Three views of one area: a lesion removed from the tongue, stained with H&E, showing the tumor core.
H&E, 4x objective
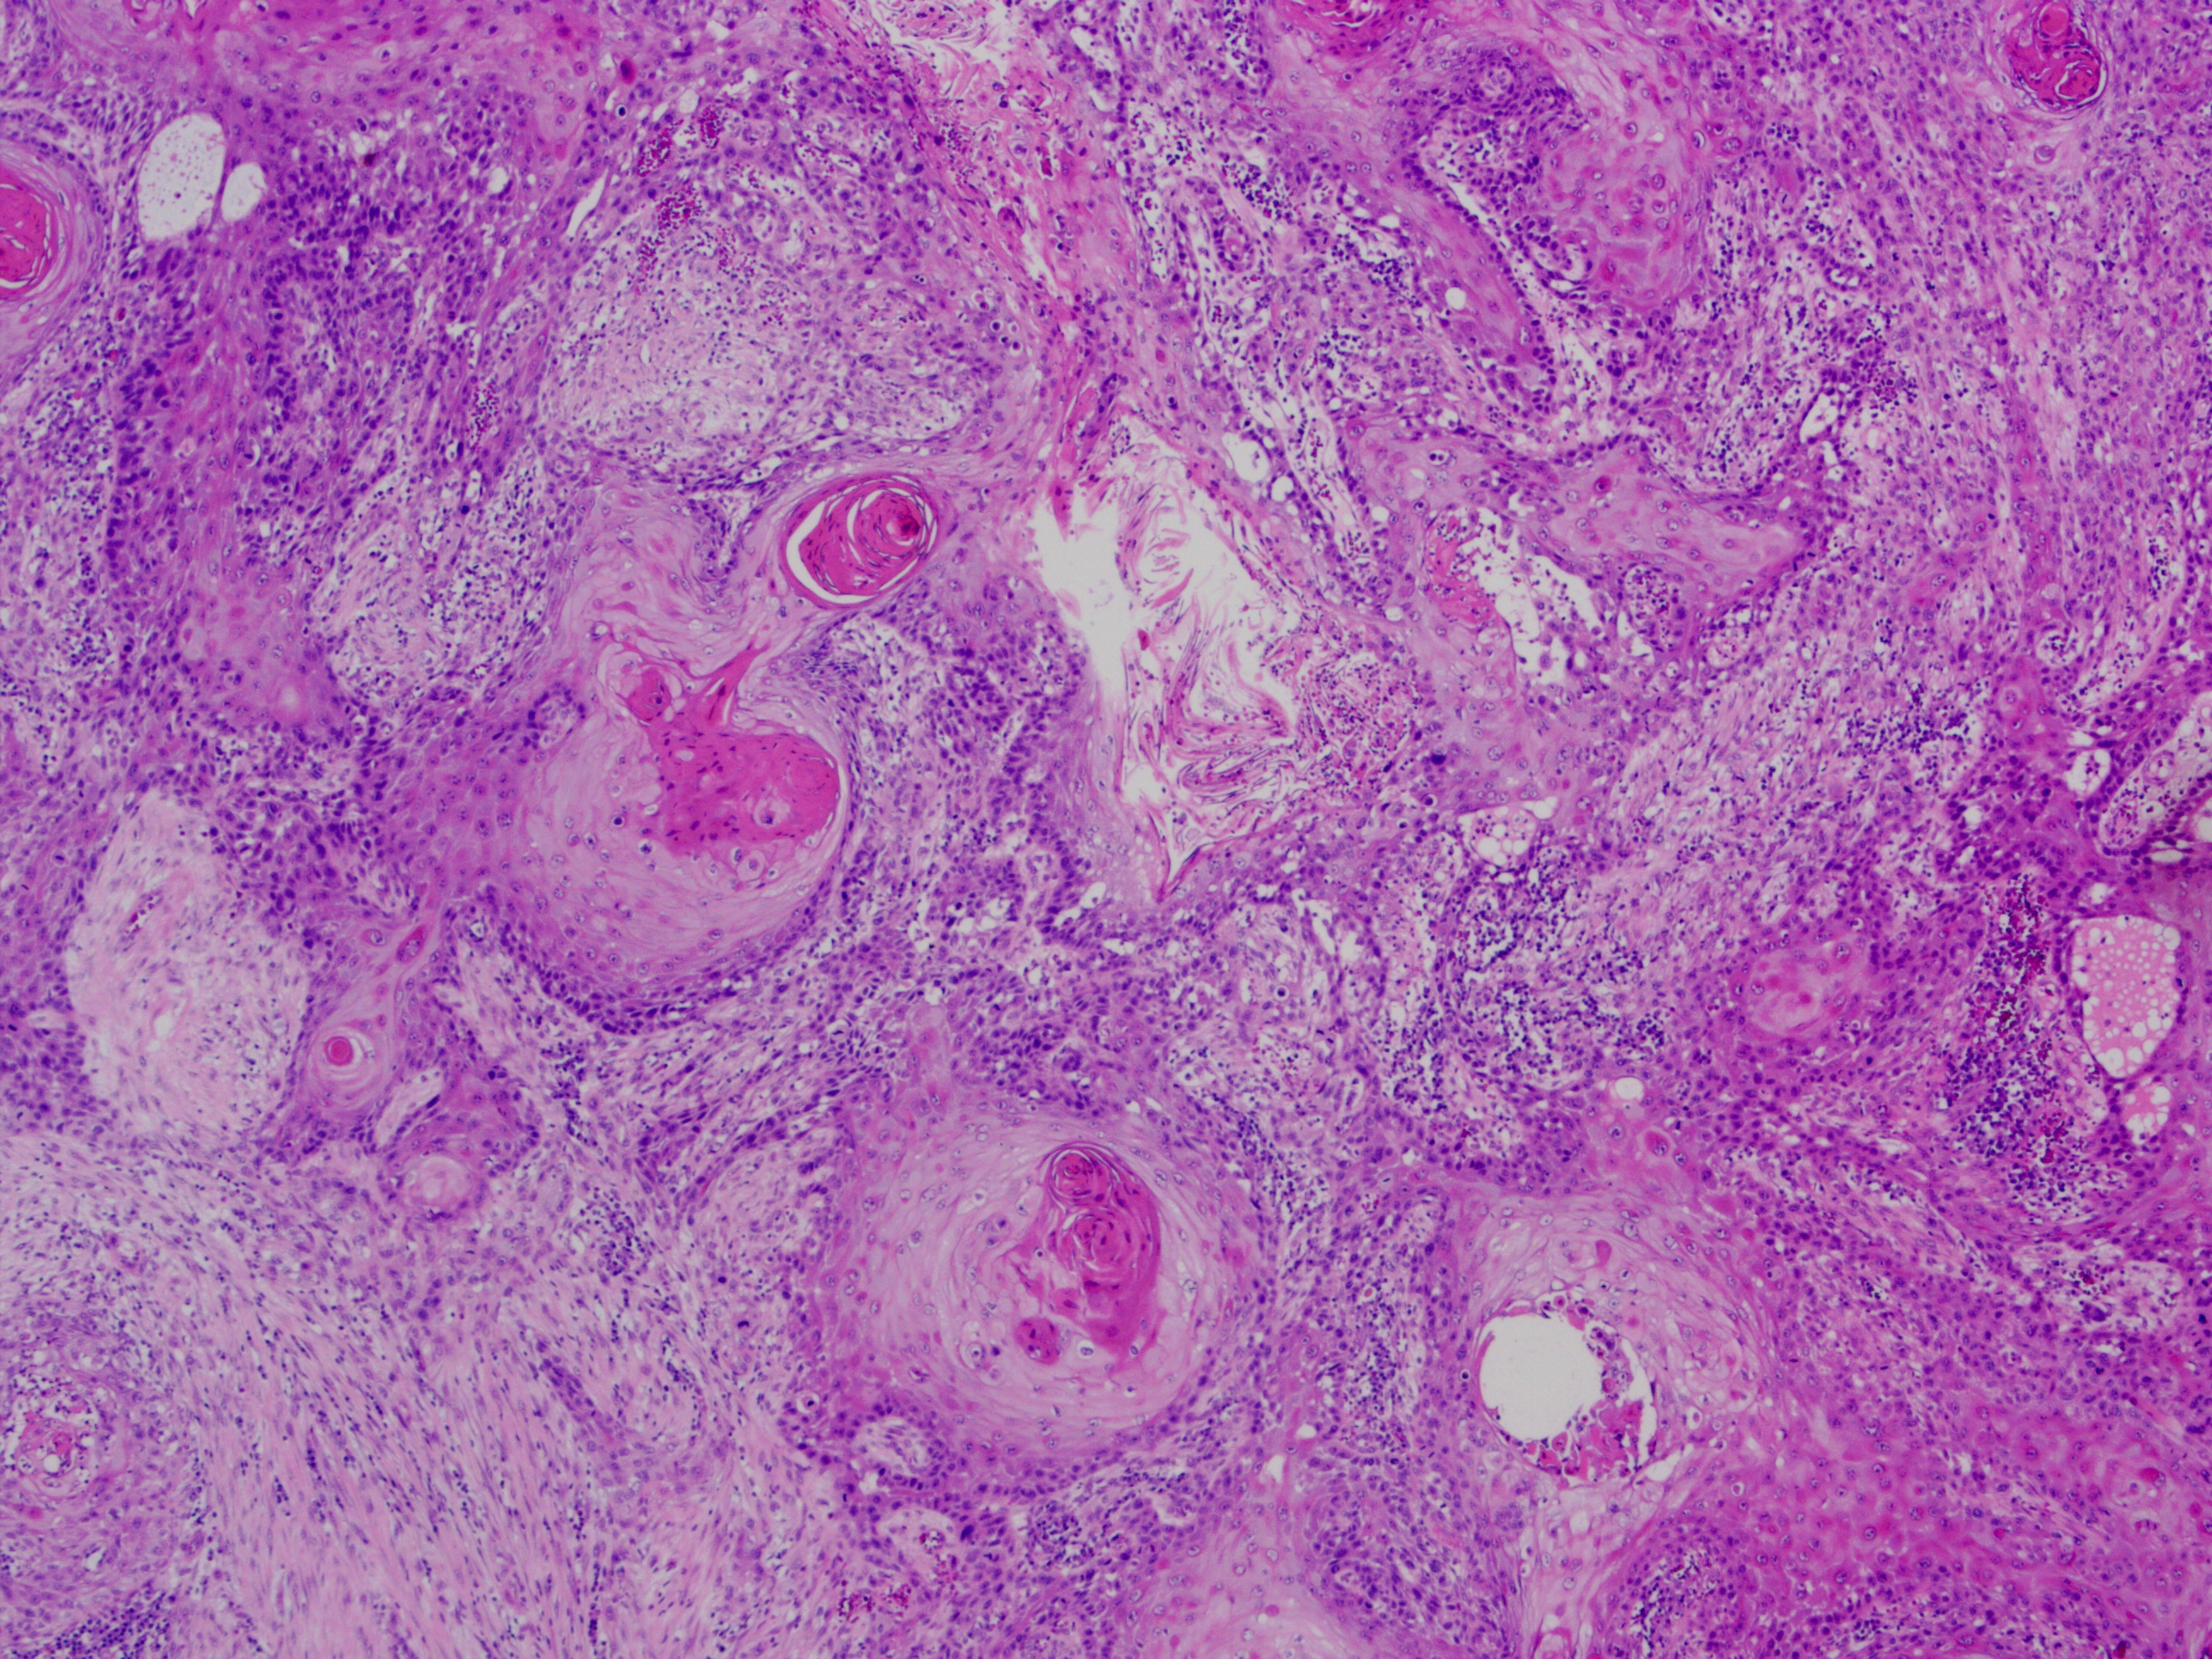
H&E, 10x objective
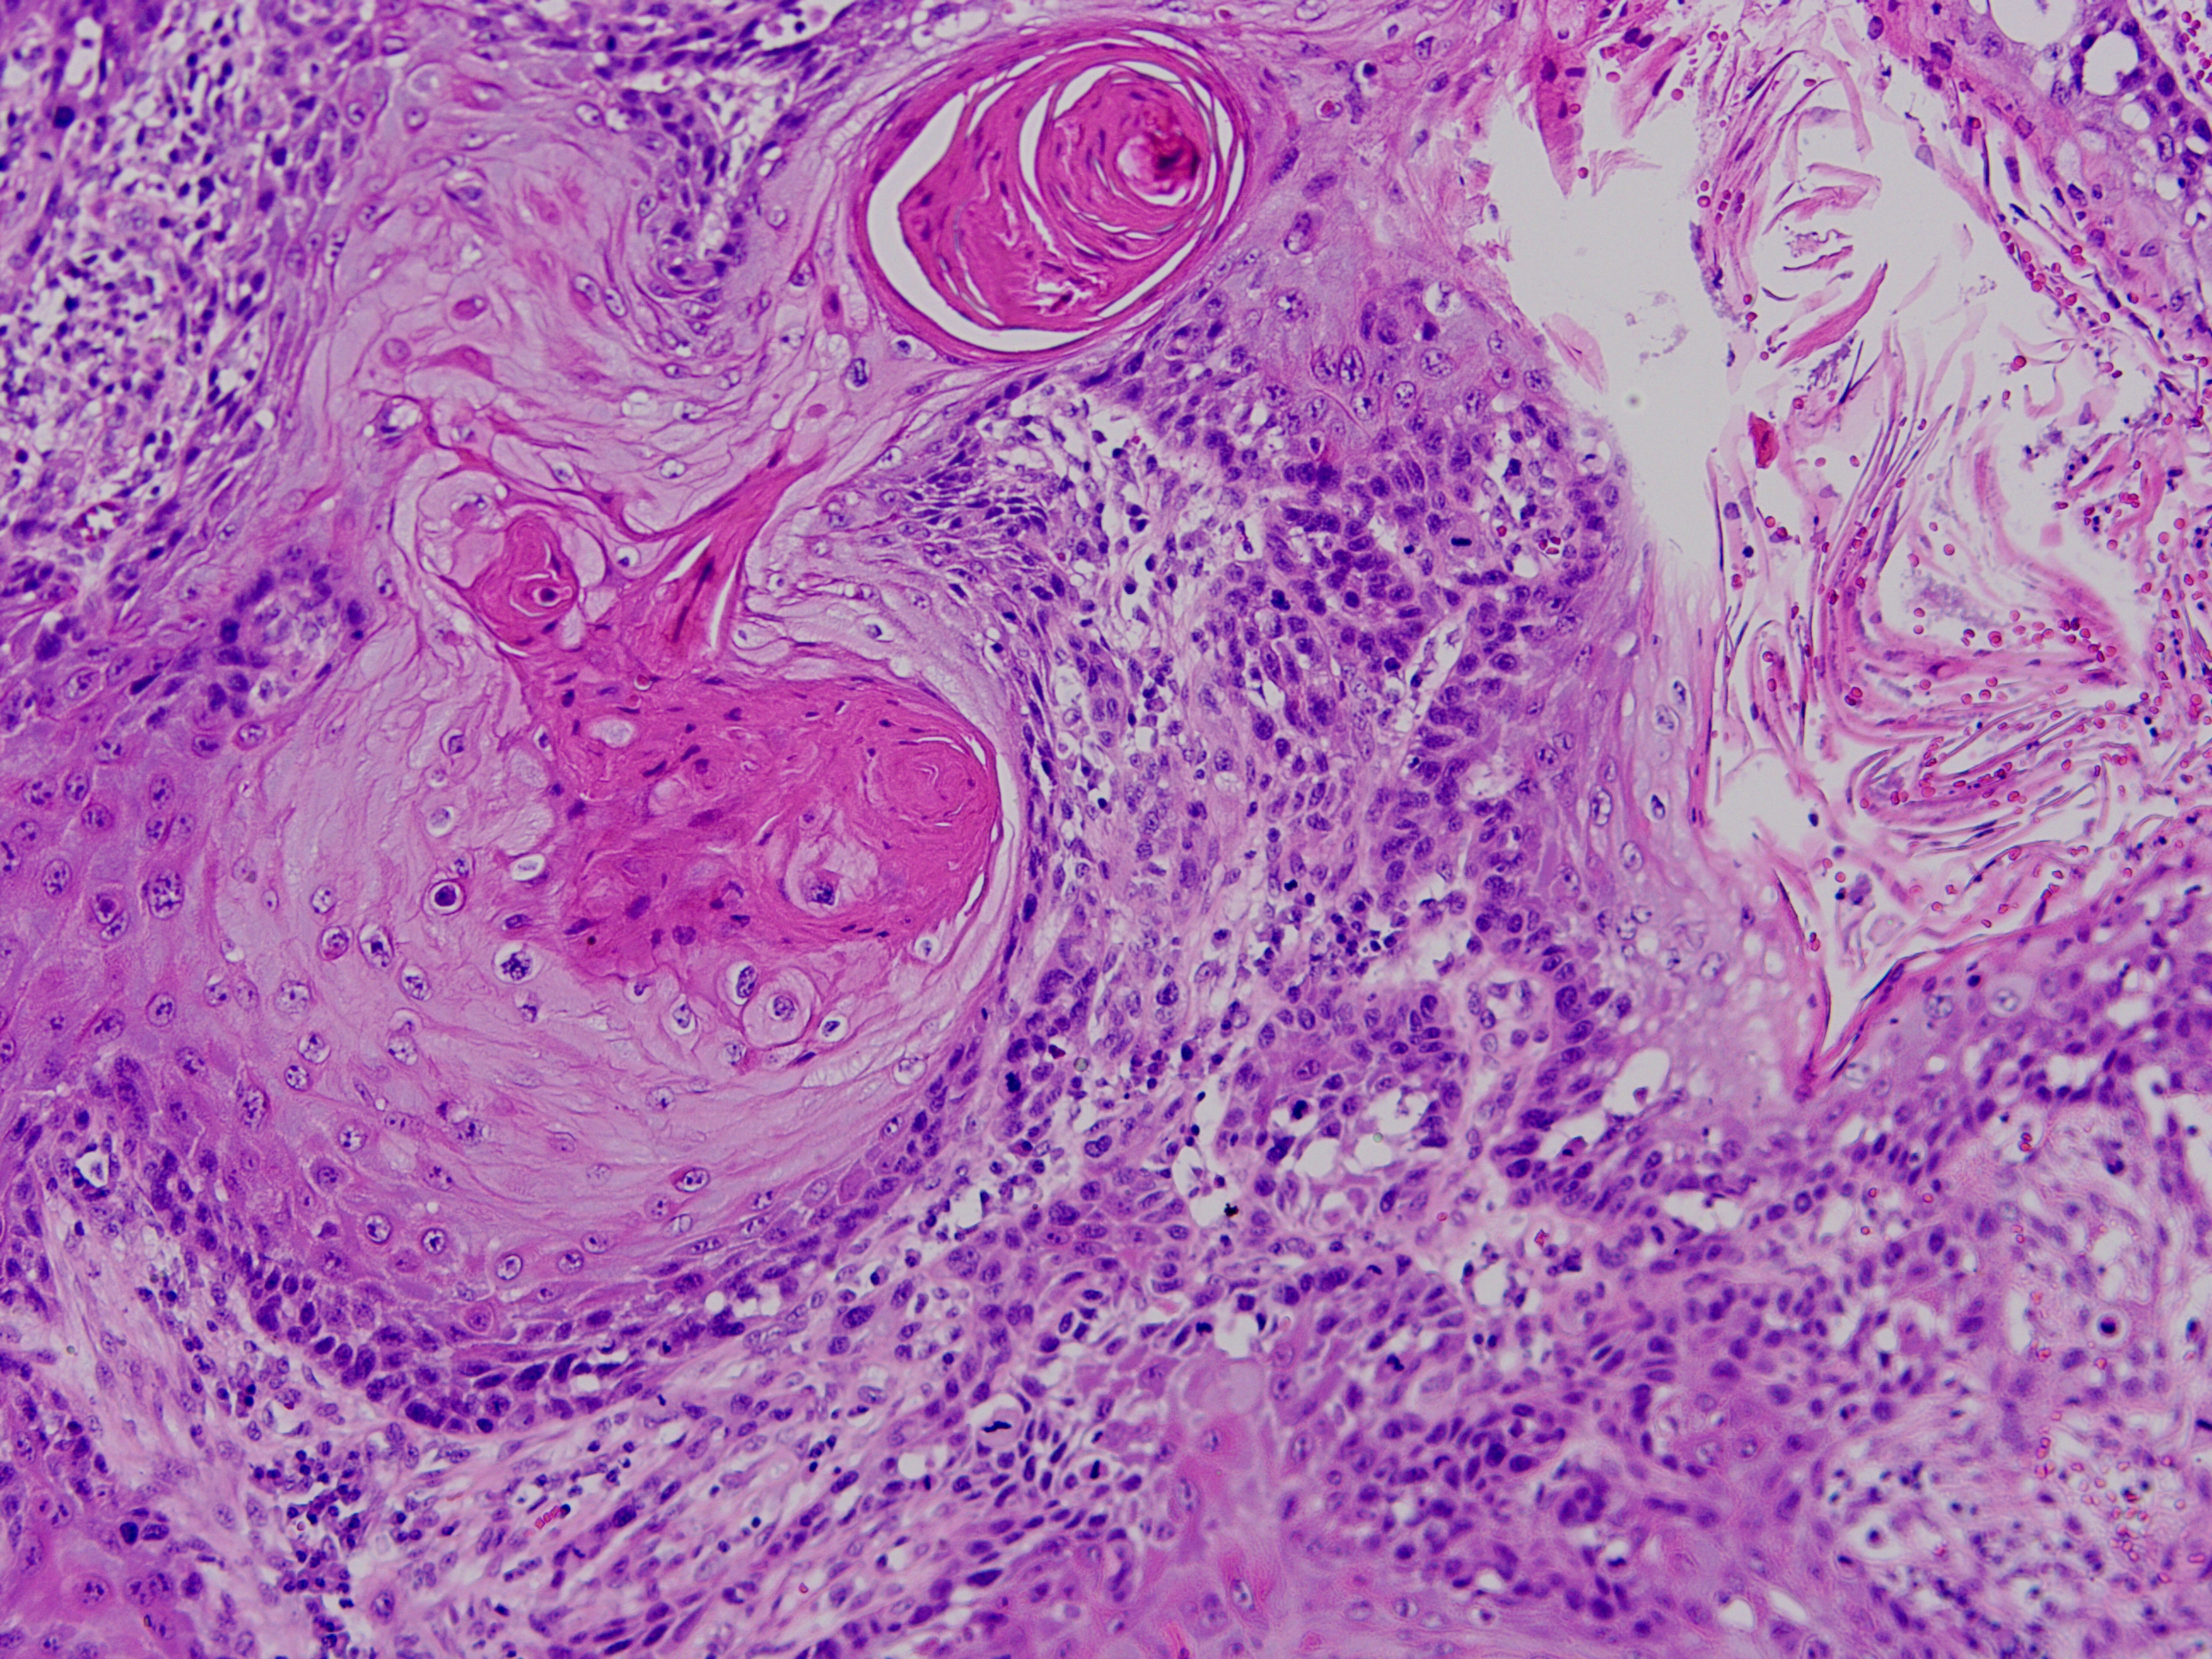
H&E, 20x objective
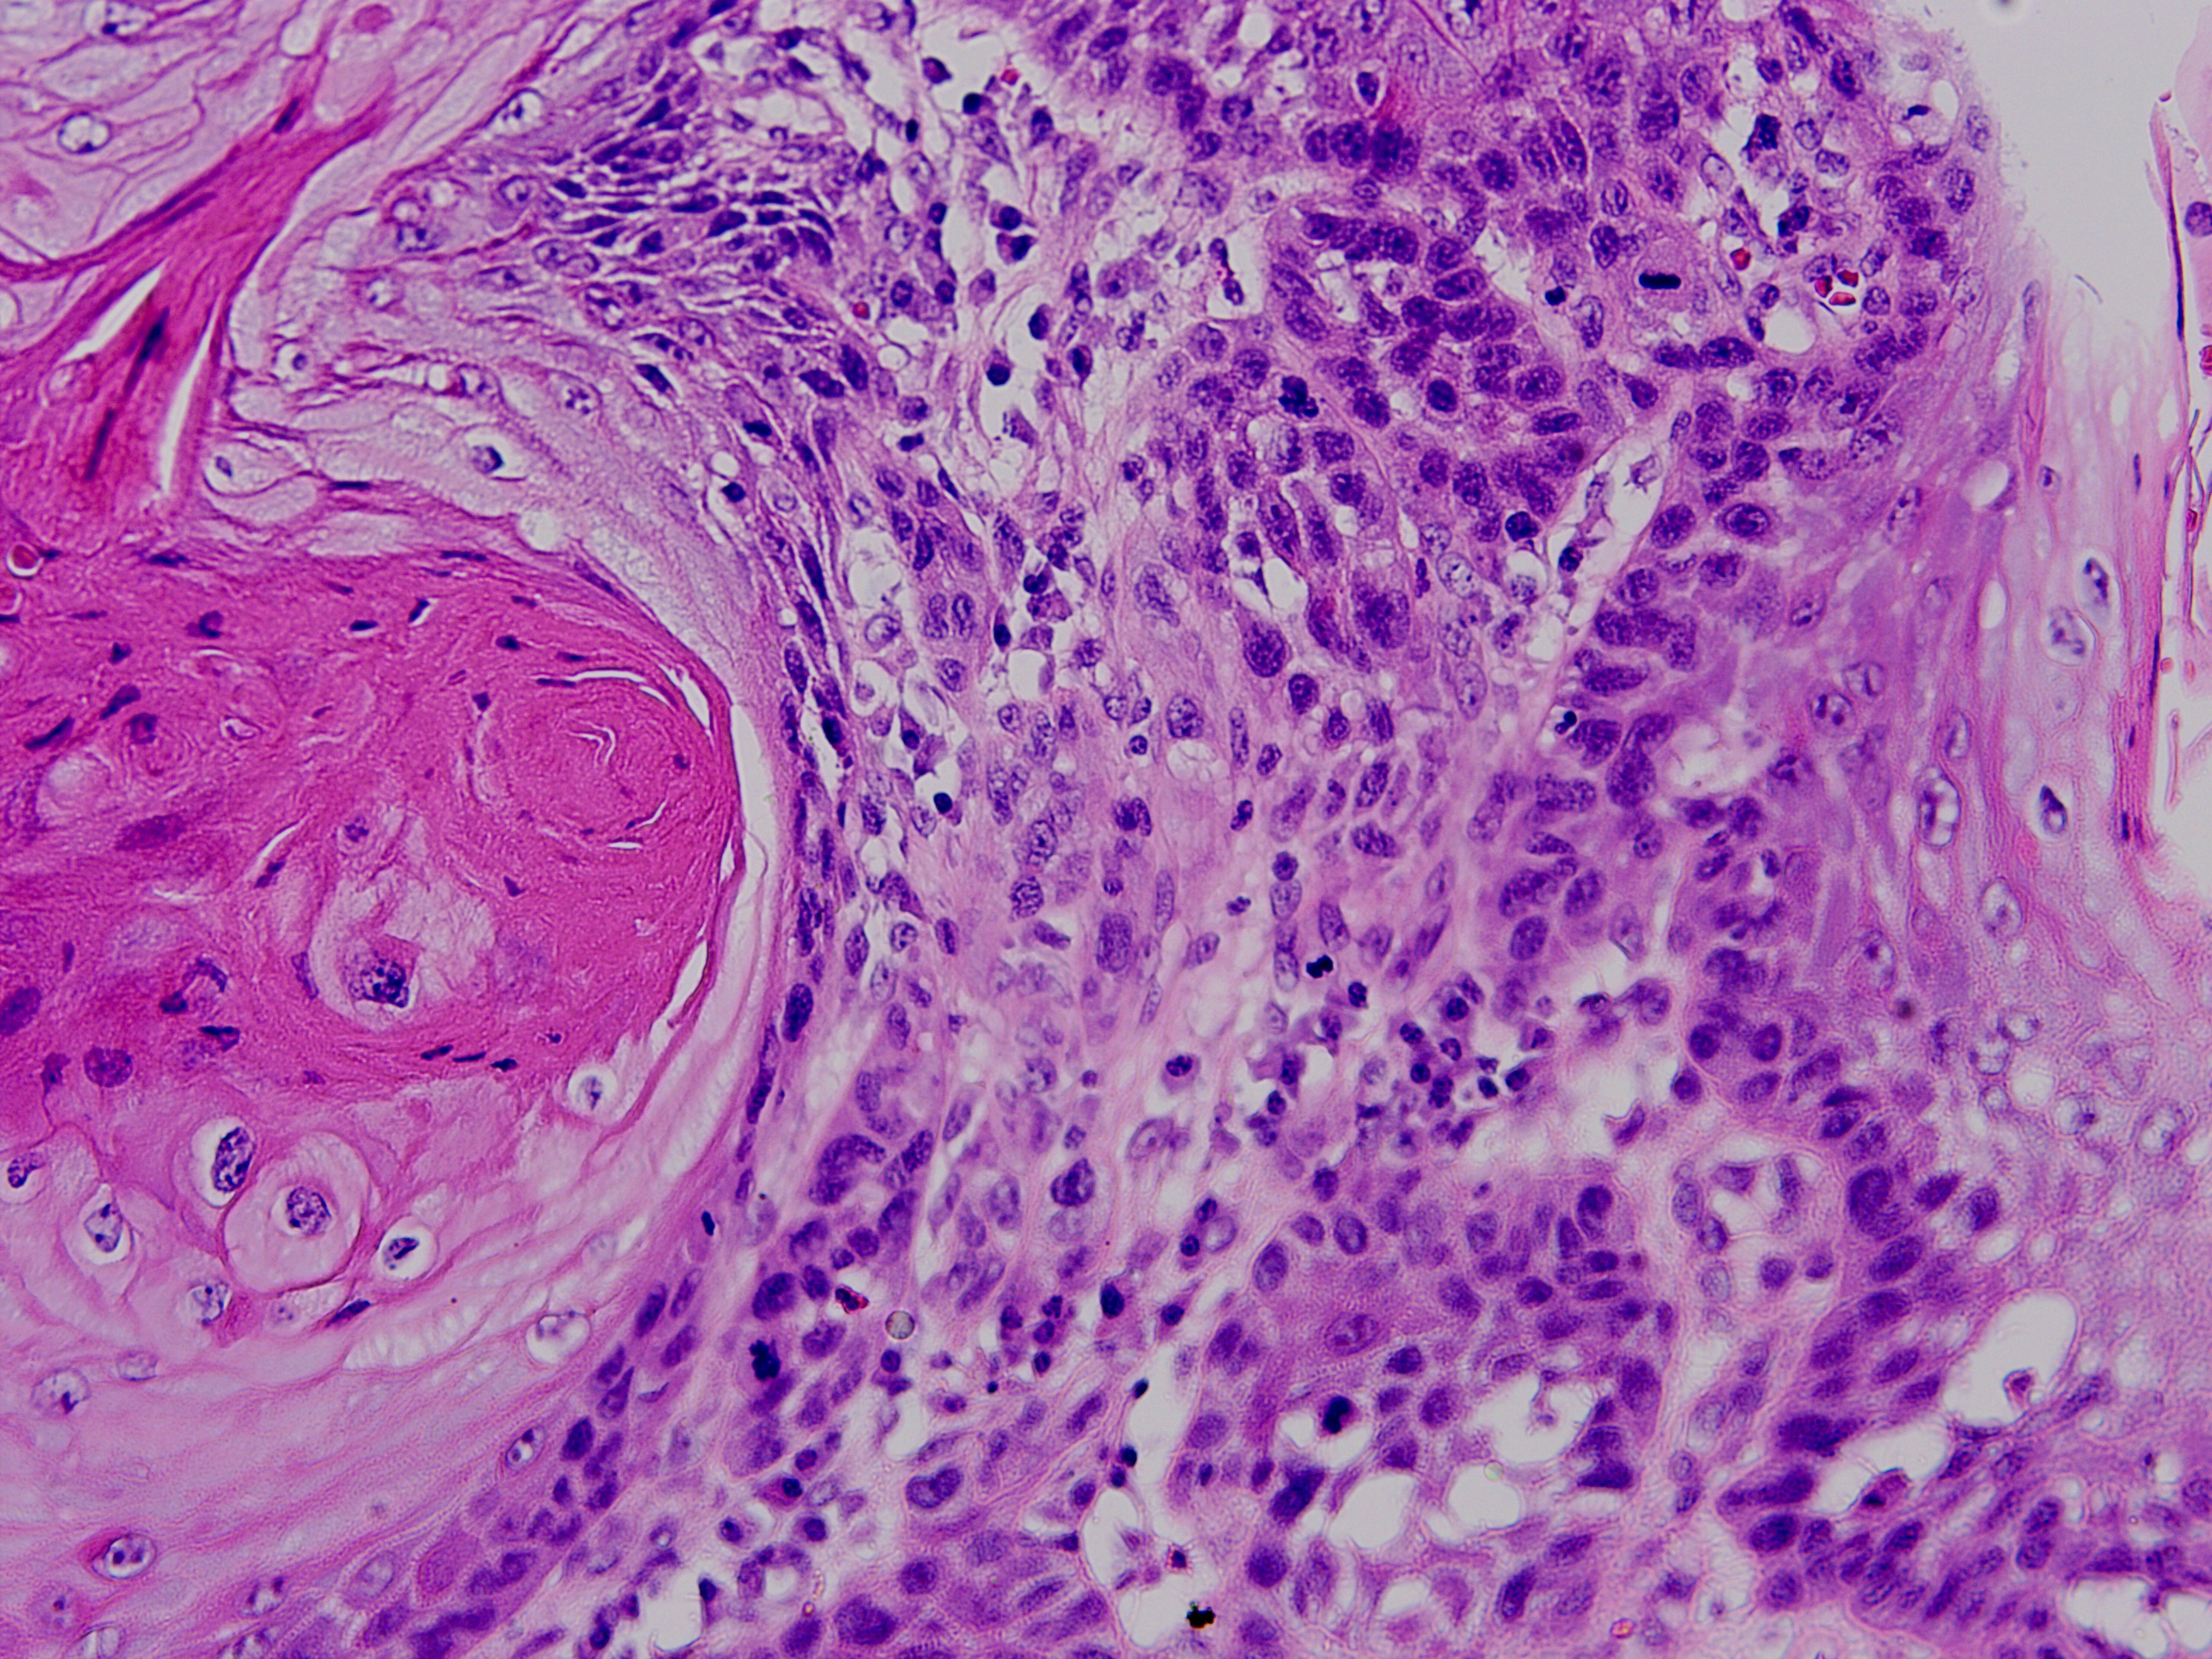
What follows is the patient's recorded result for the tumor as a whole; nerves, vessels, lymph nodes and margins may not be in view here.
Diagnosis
Squamous cell carcinoma, moderately differentiated.
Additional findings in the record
The record does not list intravascular tumor emboli, perineural invasion (PNI) or metastasis to head and neck lymph nodes. The record gives the surgical margin as negative.